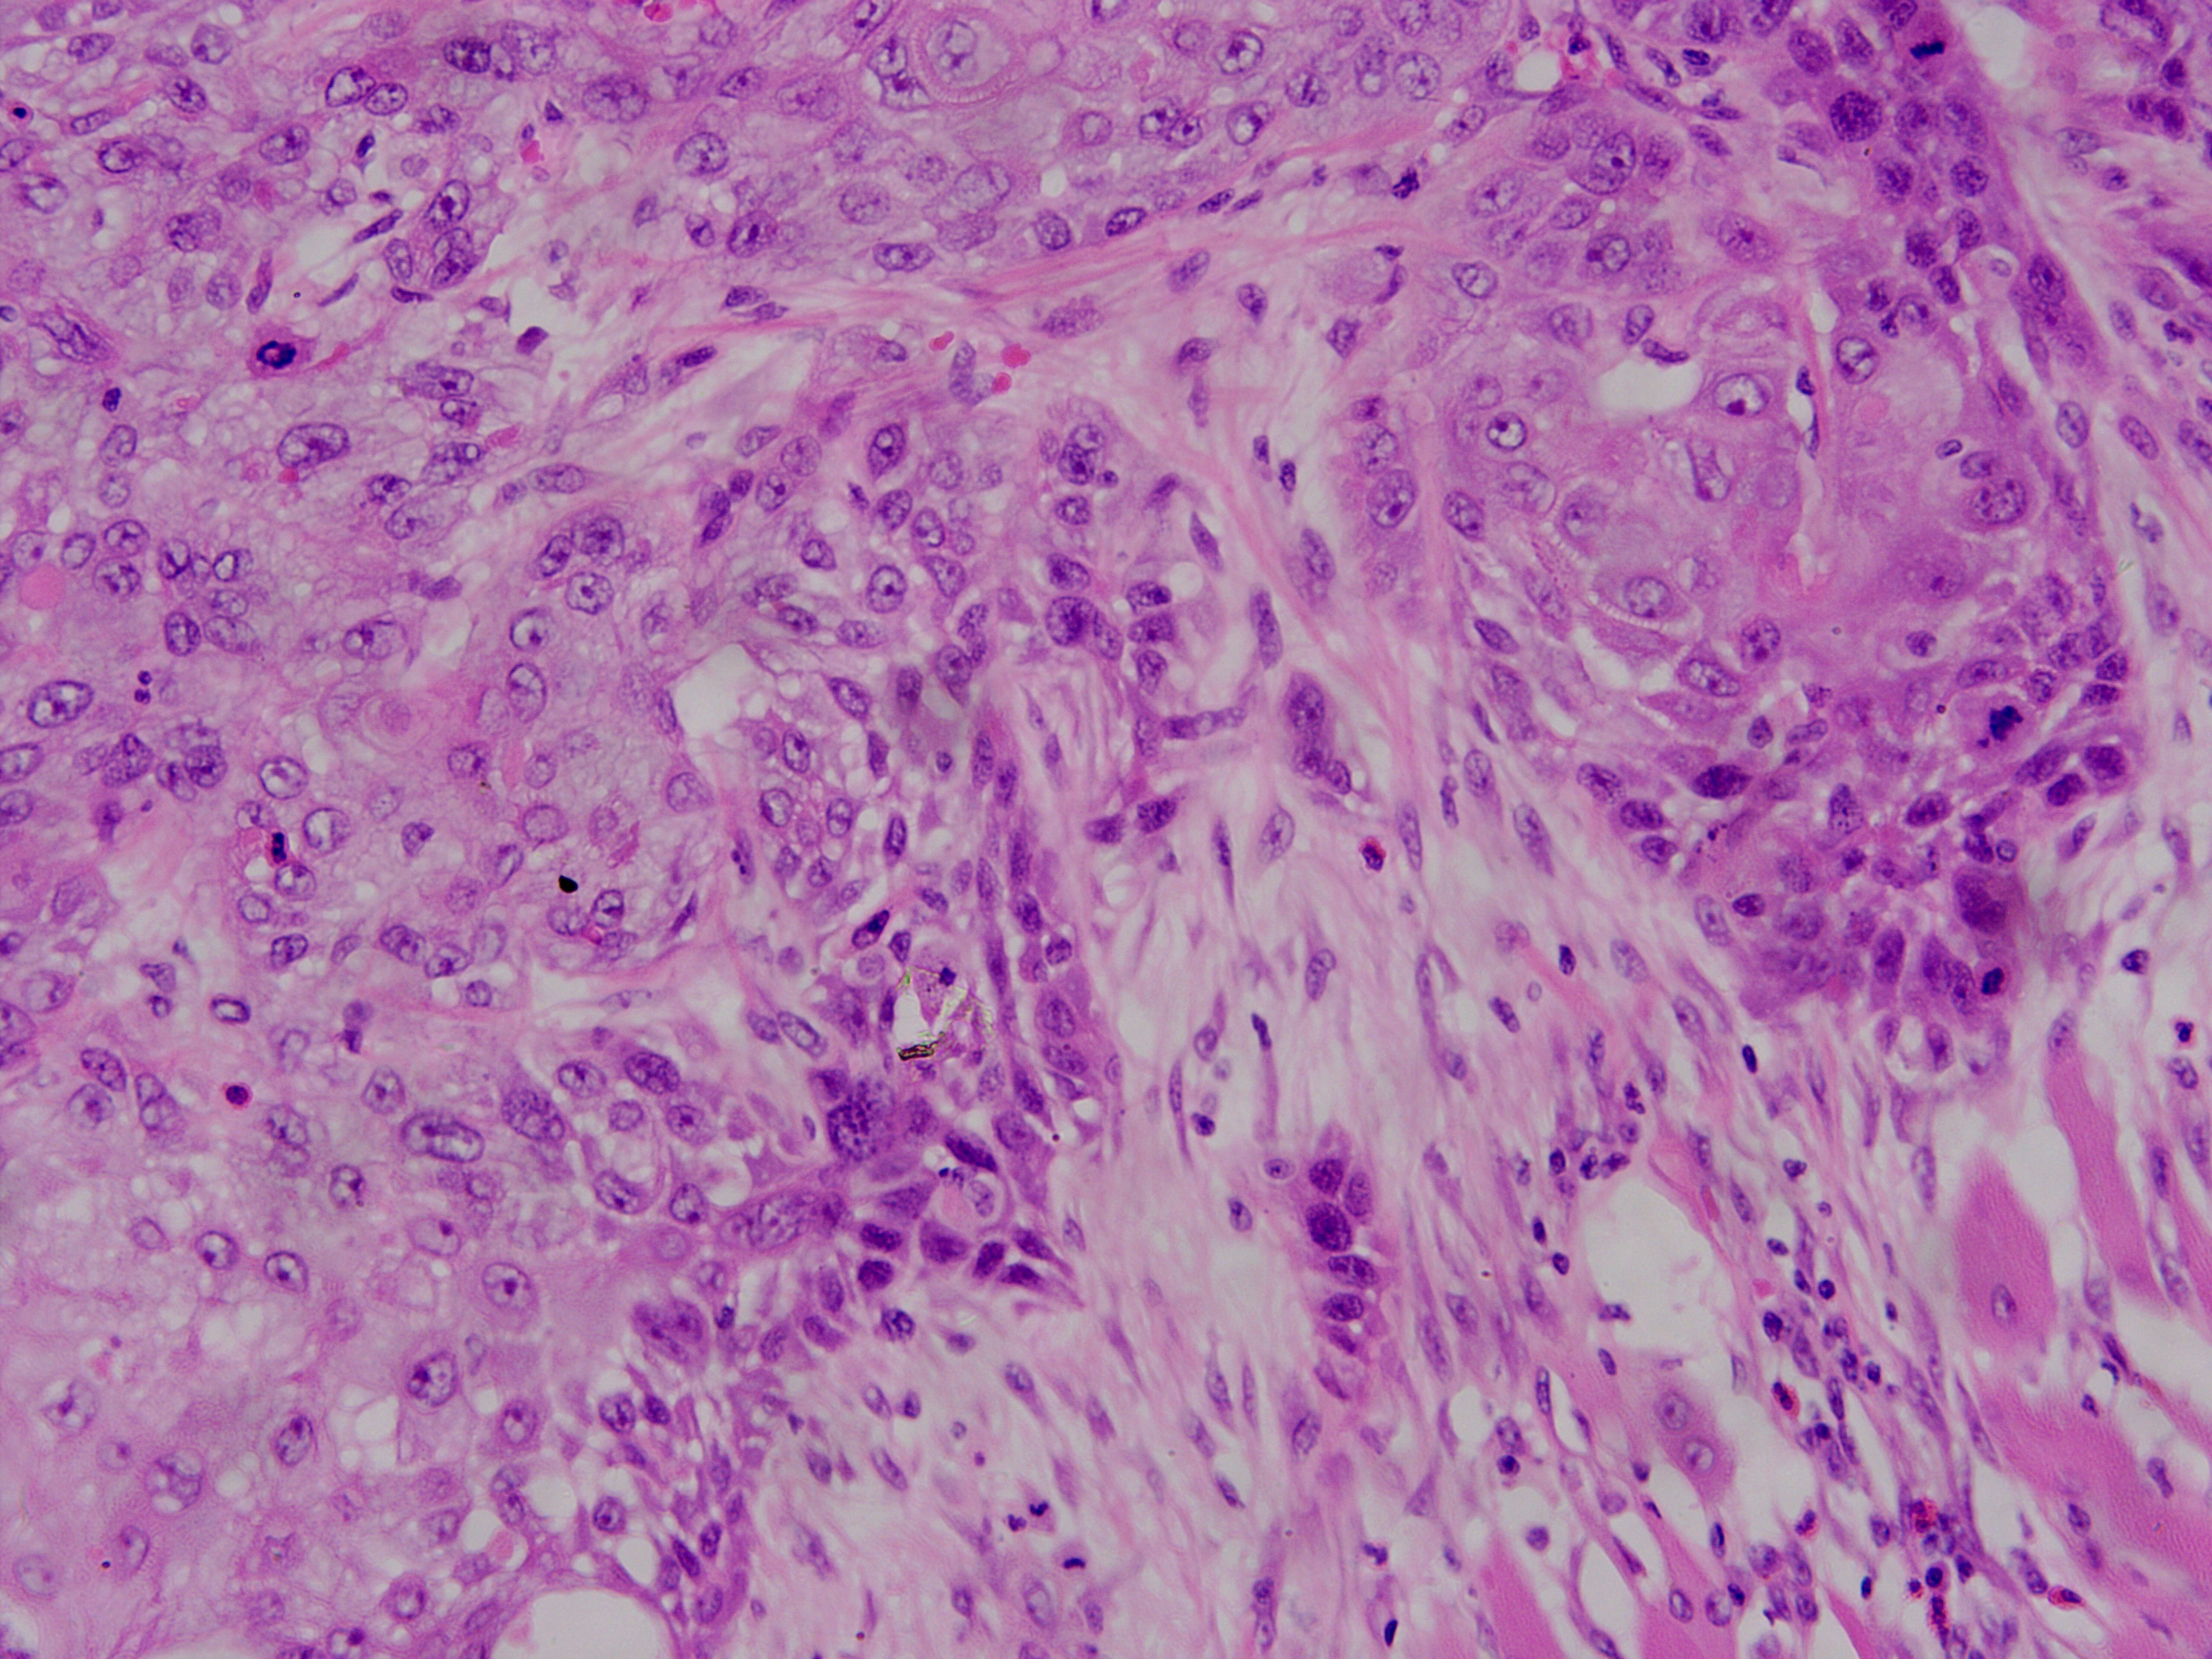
Image 1: H&E stain, ×200.
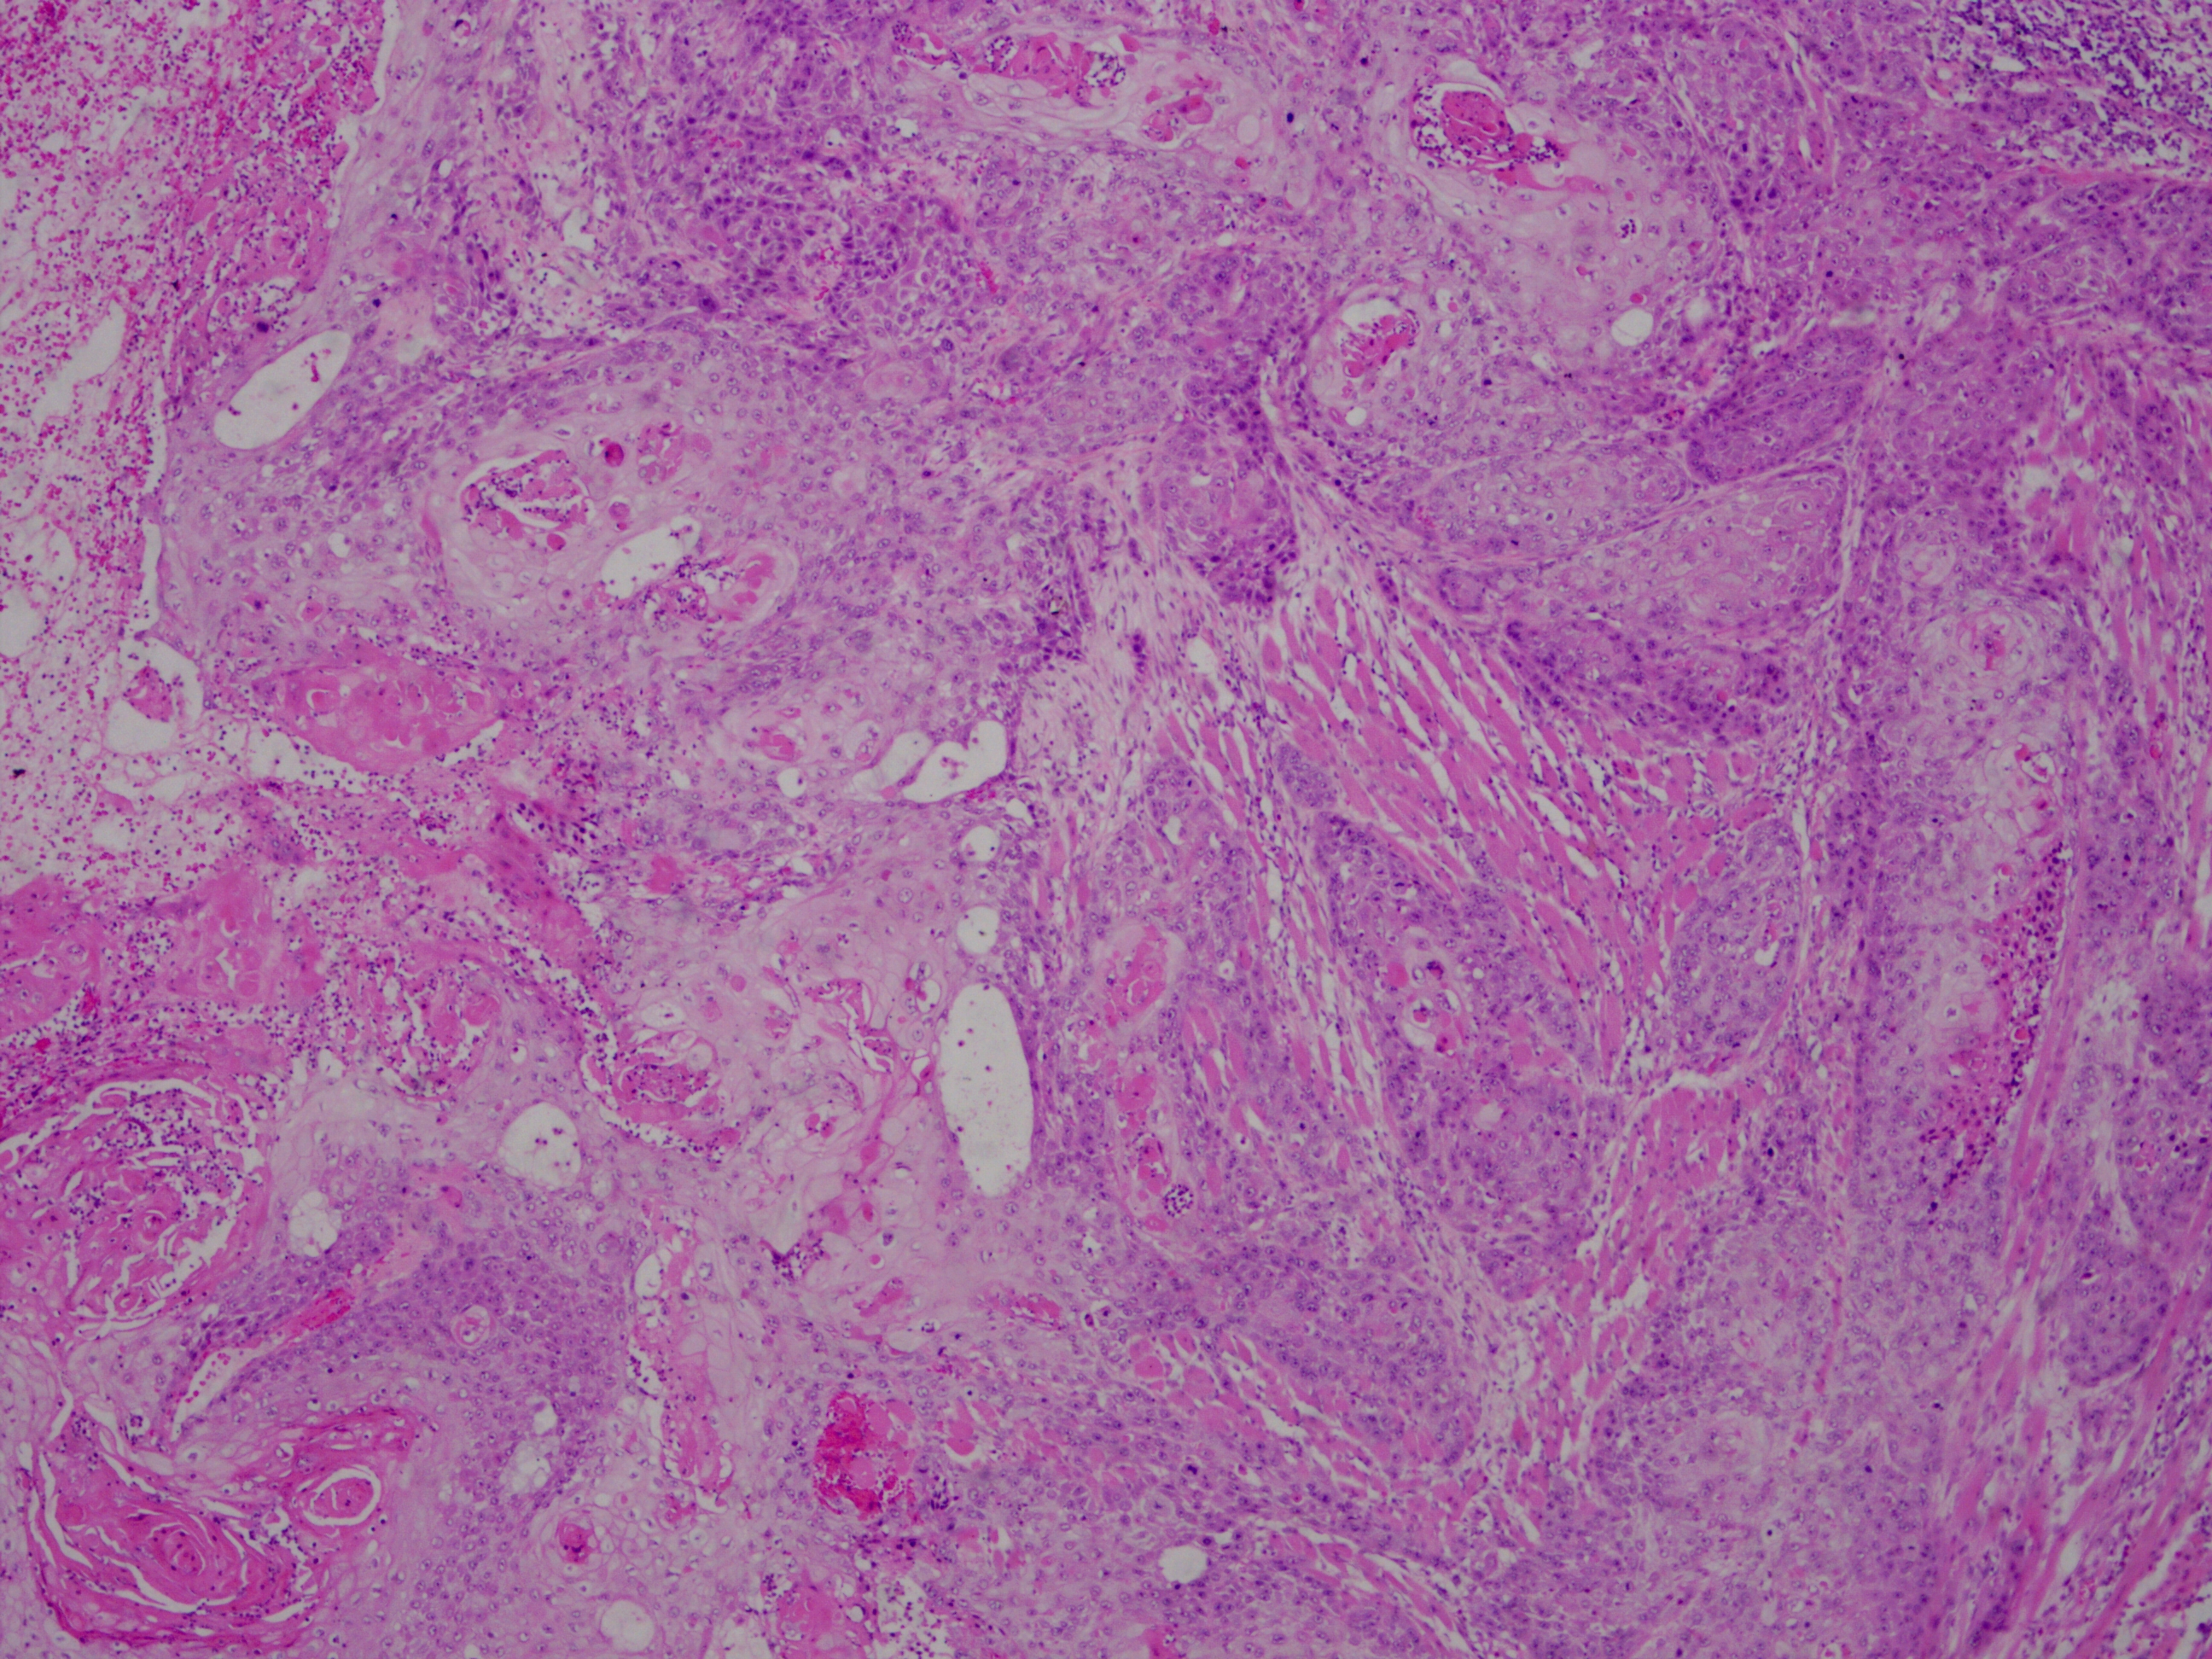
Image 2: H&E stain, ×40.
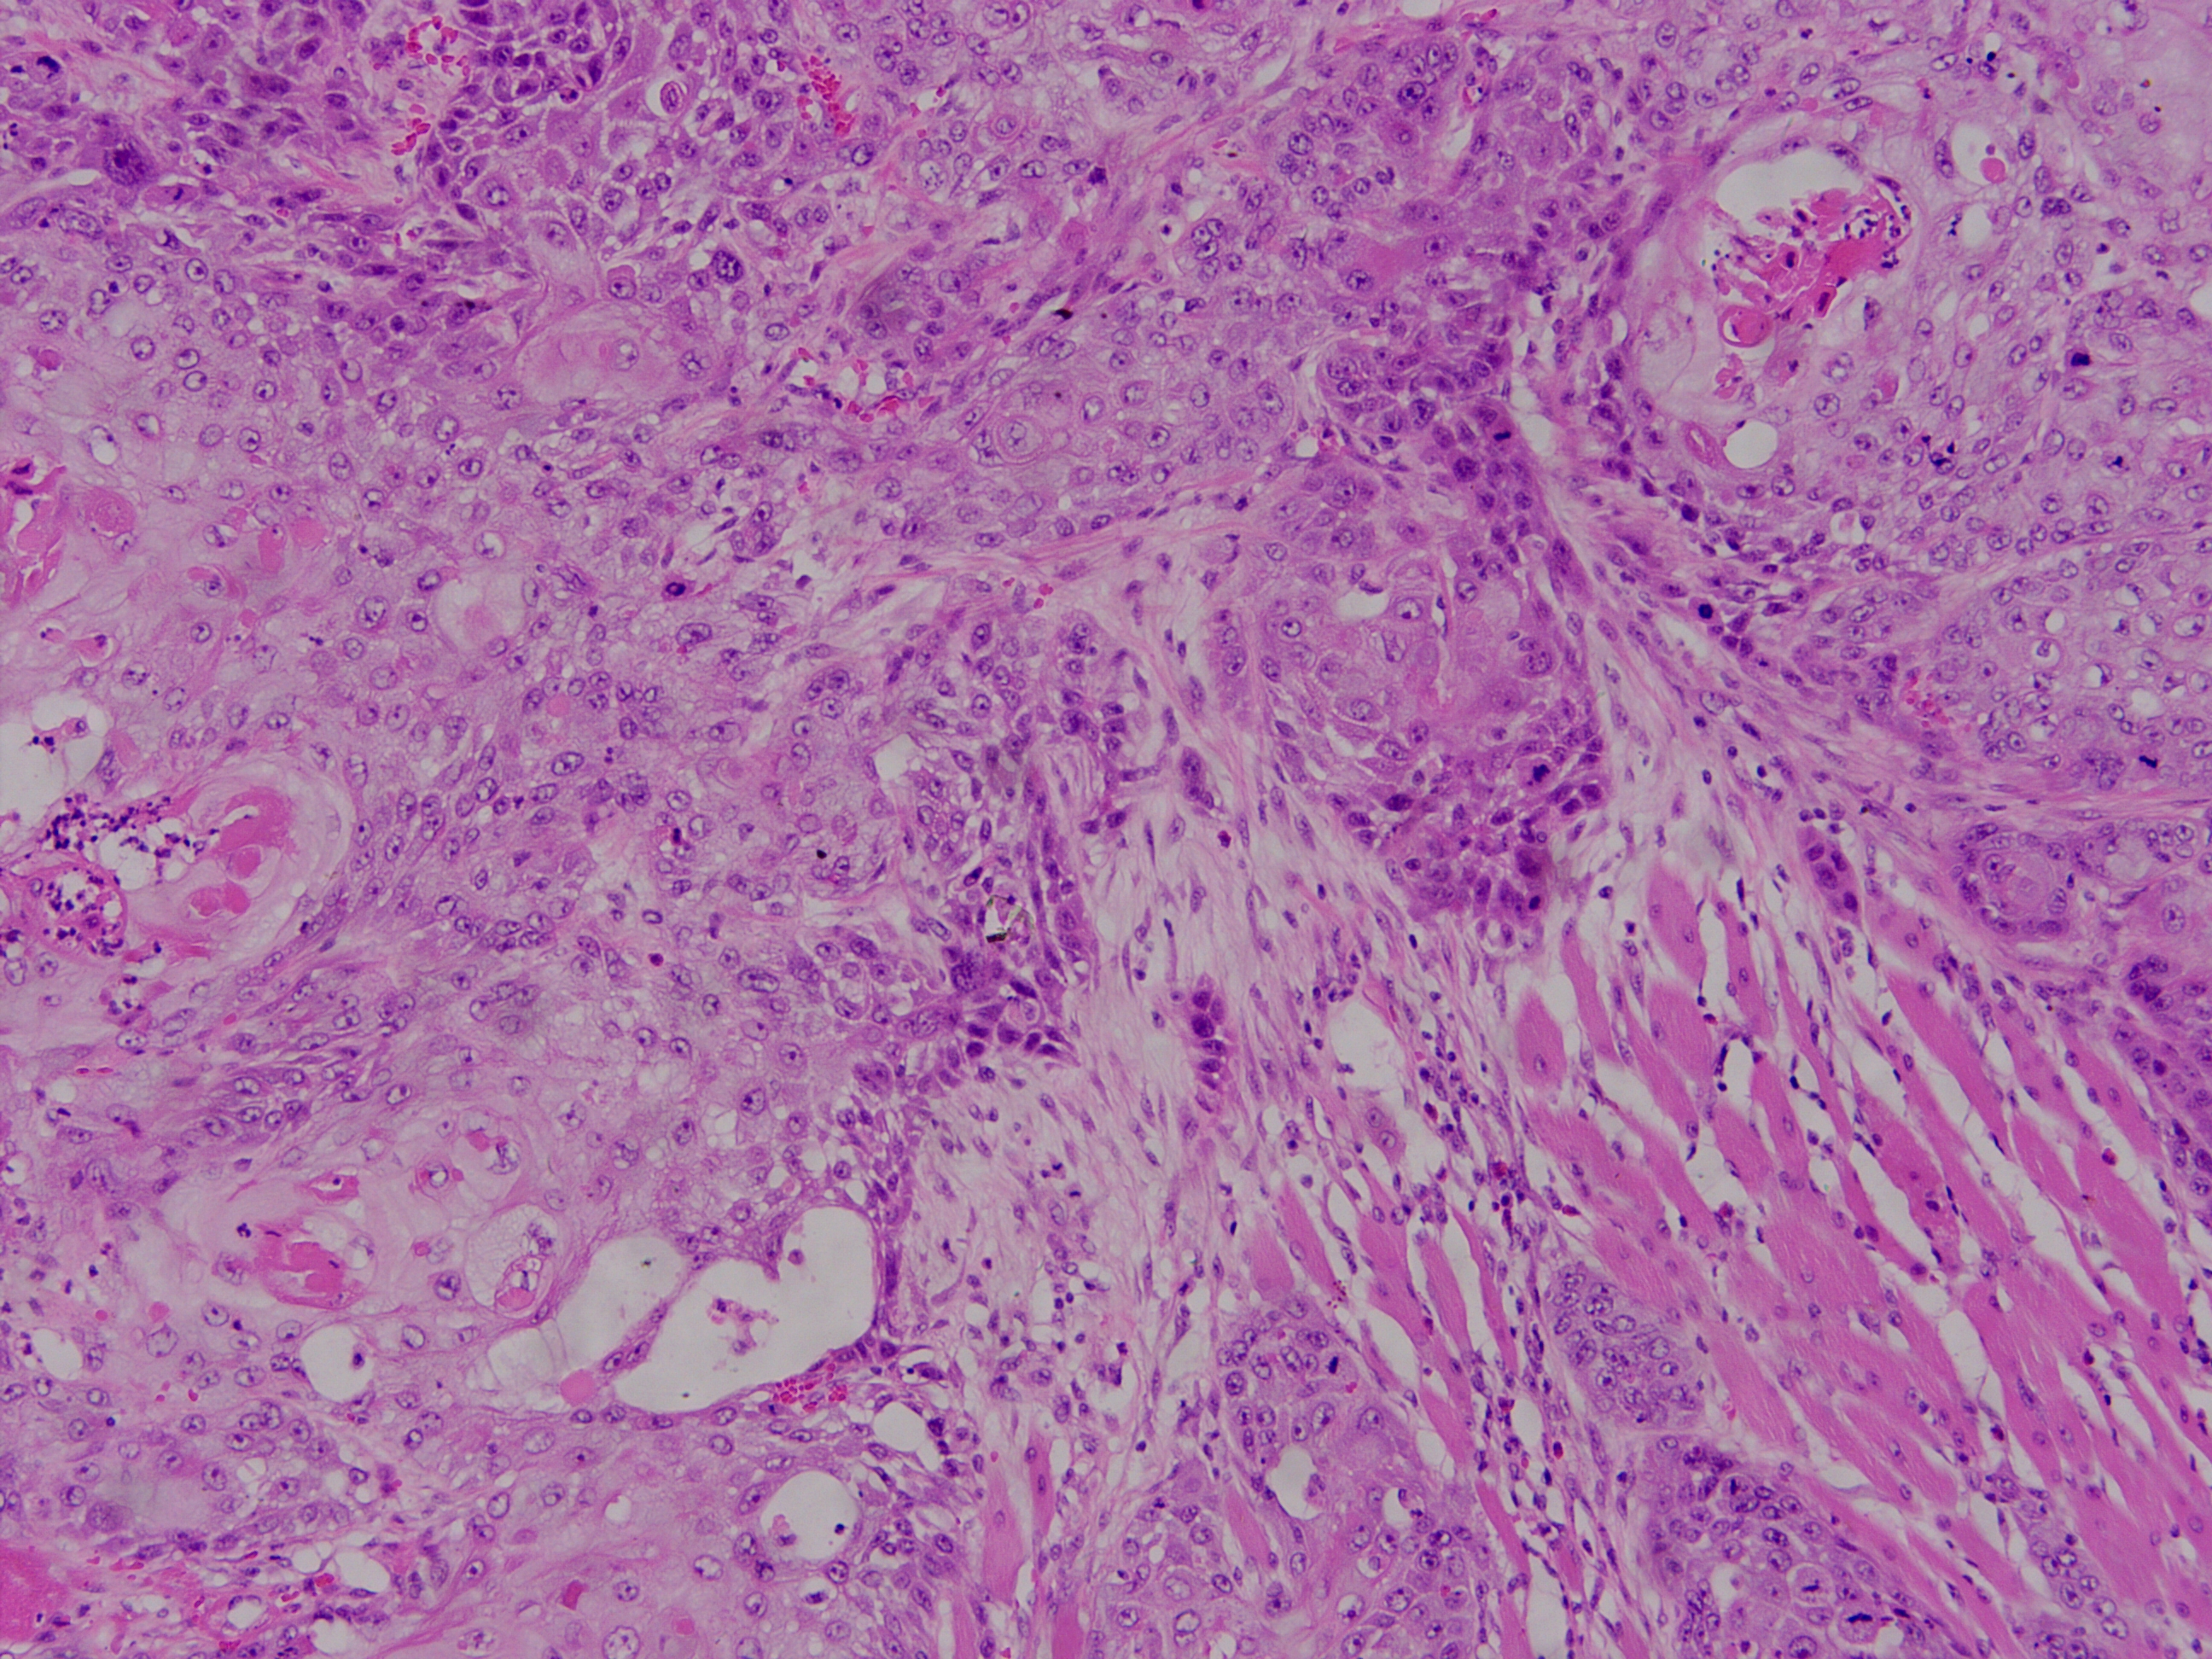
Image 3: H&E stain, ×100.
Hematoxylin and eosin section from the tongue, with the central part of the tumor photographed through the microscope.
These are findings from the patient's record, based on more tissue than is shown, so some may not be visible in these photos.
The diagnosis is moderately differentiated squamous cell carcinoma of the tongue. The patient's record lists intravascular tumor emboli. No evidence of perineural invasion or regional lymph node metastasis is recorded. The resection margin was clear of tumor.